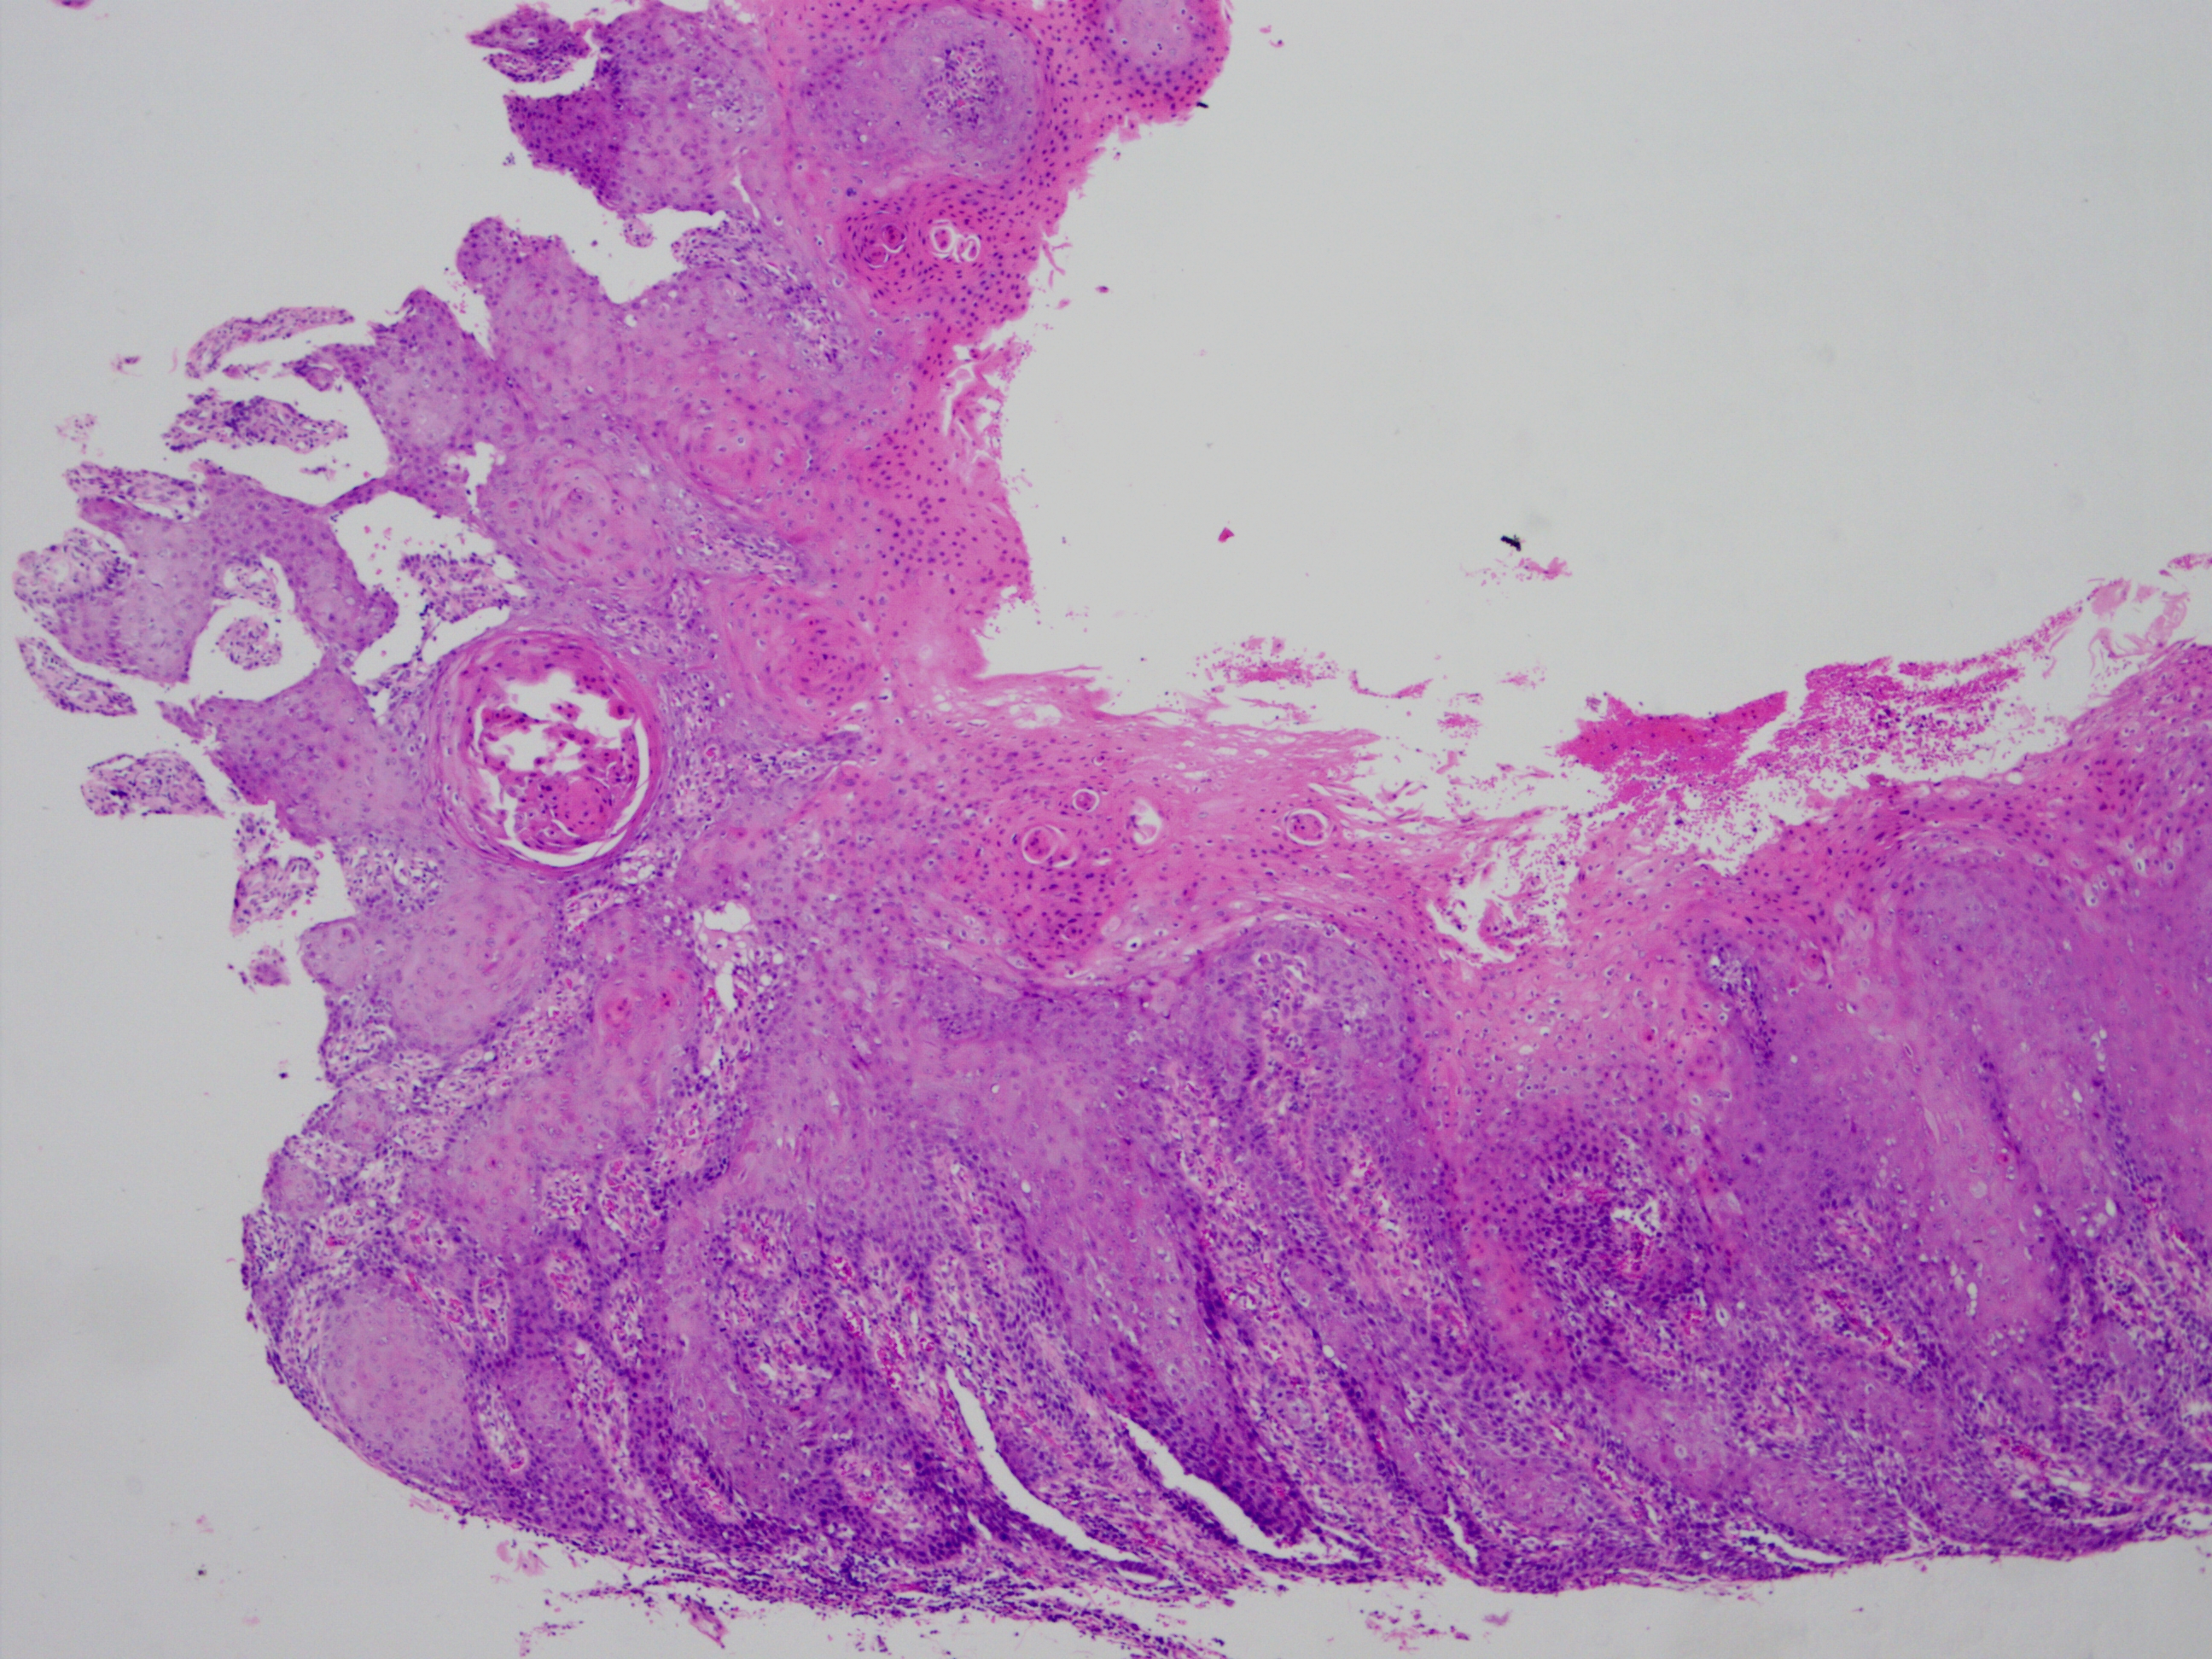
View 1: 4x objective.
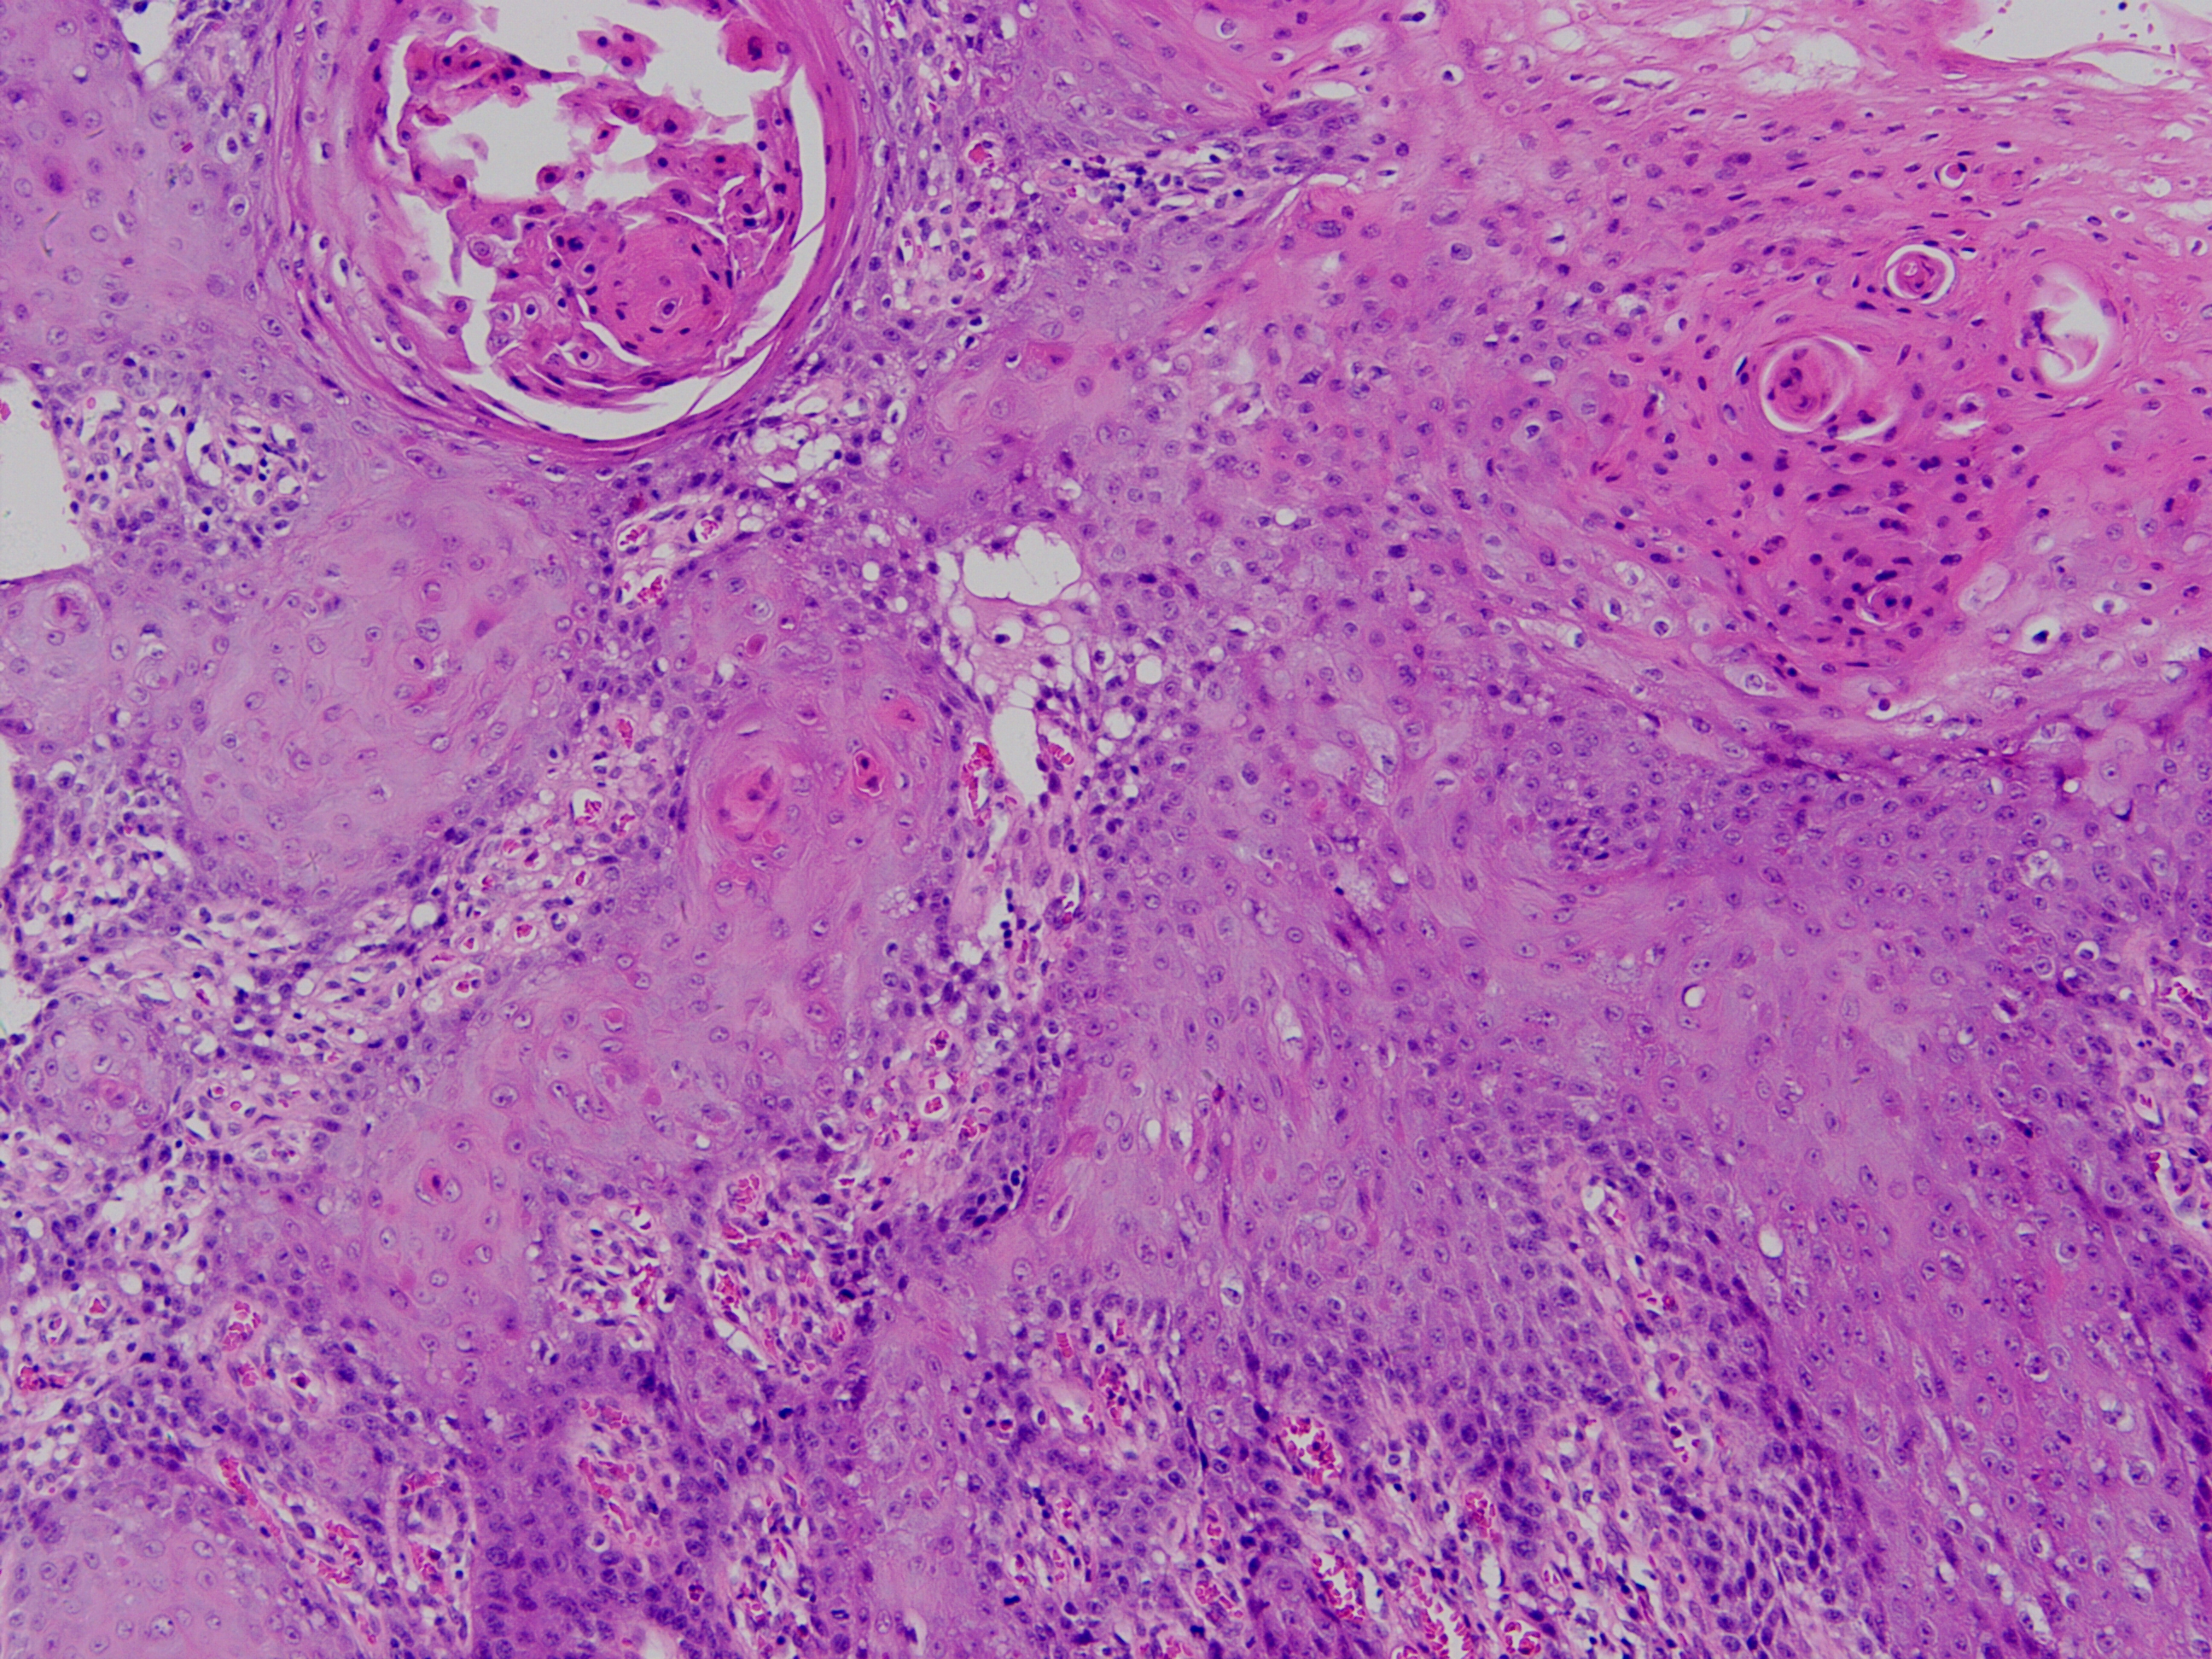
View 2: 10x objective.
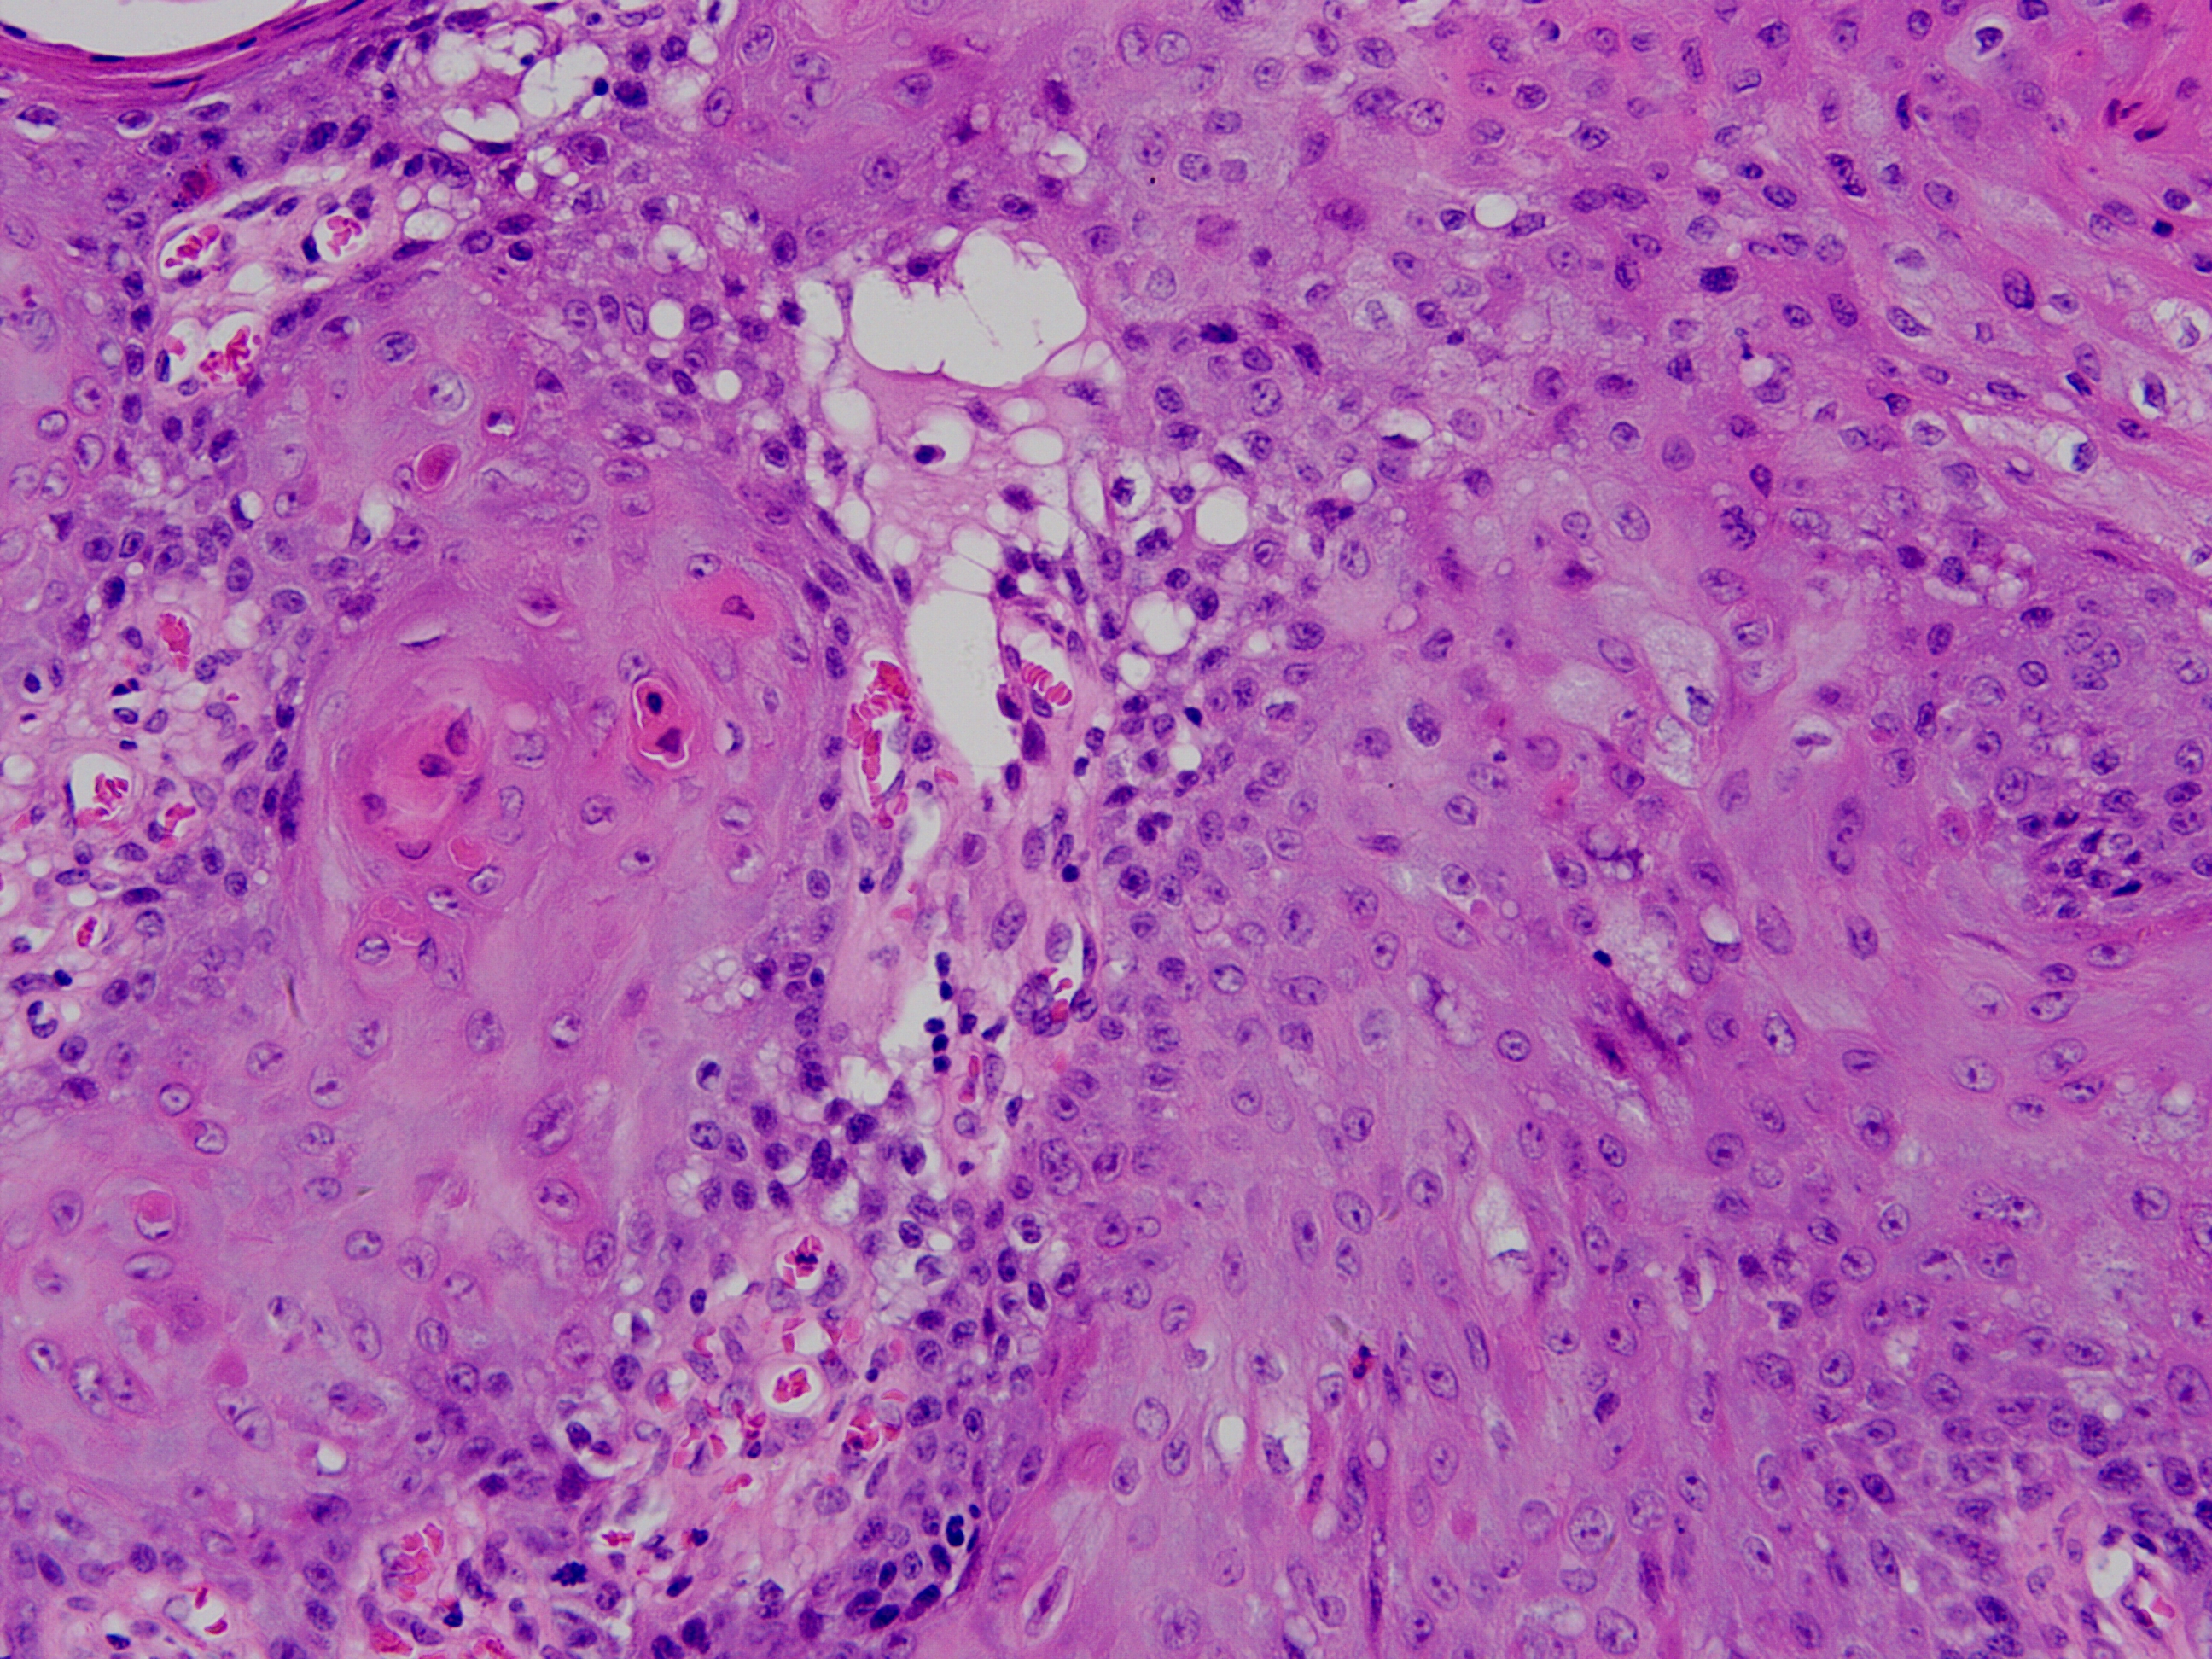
View 3: 20x objective.
Formalin-fixed, paraffin-embedded tissue from the inner cheek, stained with H&E; three microscope photos from the center of the lesion.
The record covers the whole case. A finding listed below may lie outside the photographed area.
The tumor was diagnosed as well differentiated squamous cell carcinoma (G1). The record does not list perineural invasion, vascular invasion or regional lymph node metastasis. The surgical margin was clear of tumor.